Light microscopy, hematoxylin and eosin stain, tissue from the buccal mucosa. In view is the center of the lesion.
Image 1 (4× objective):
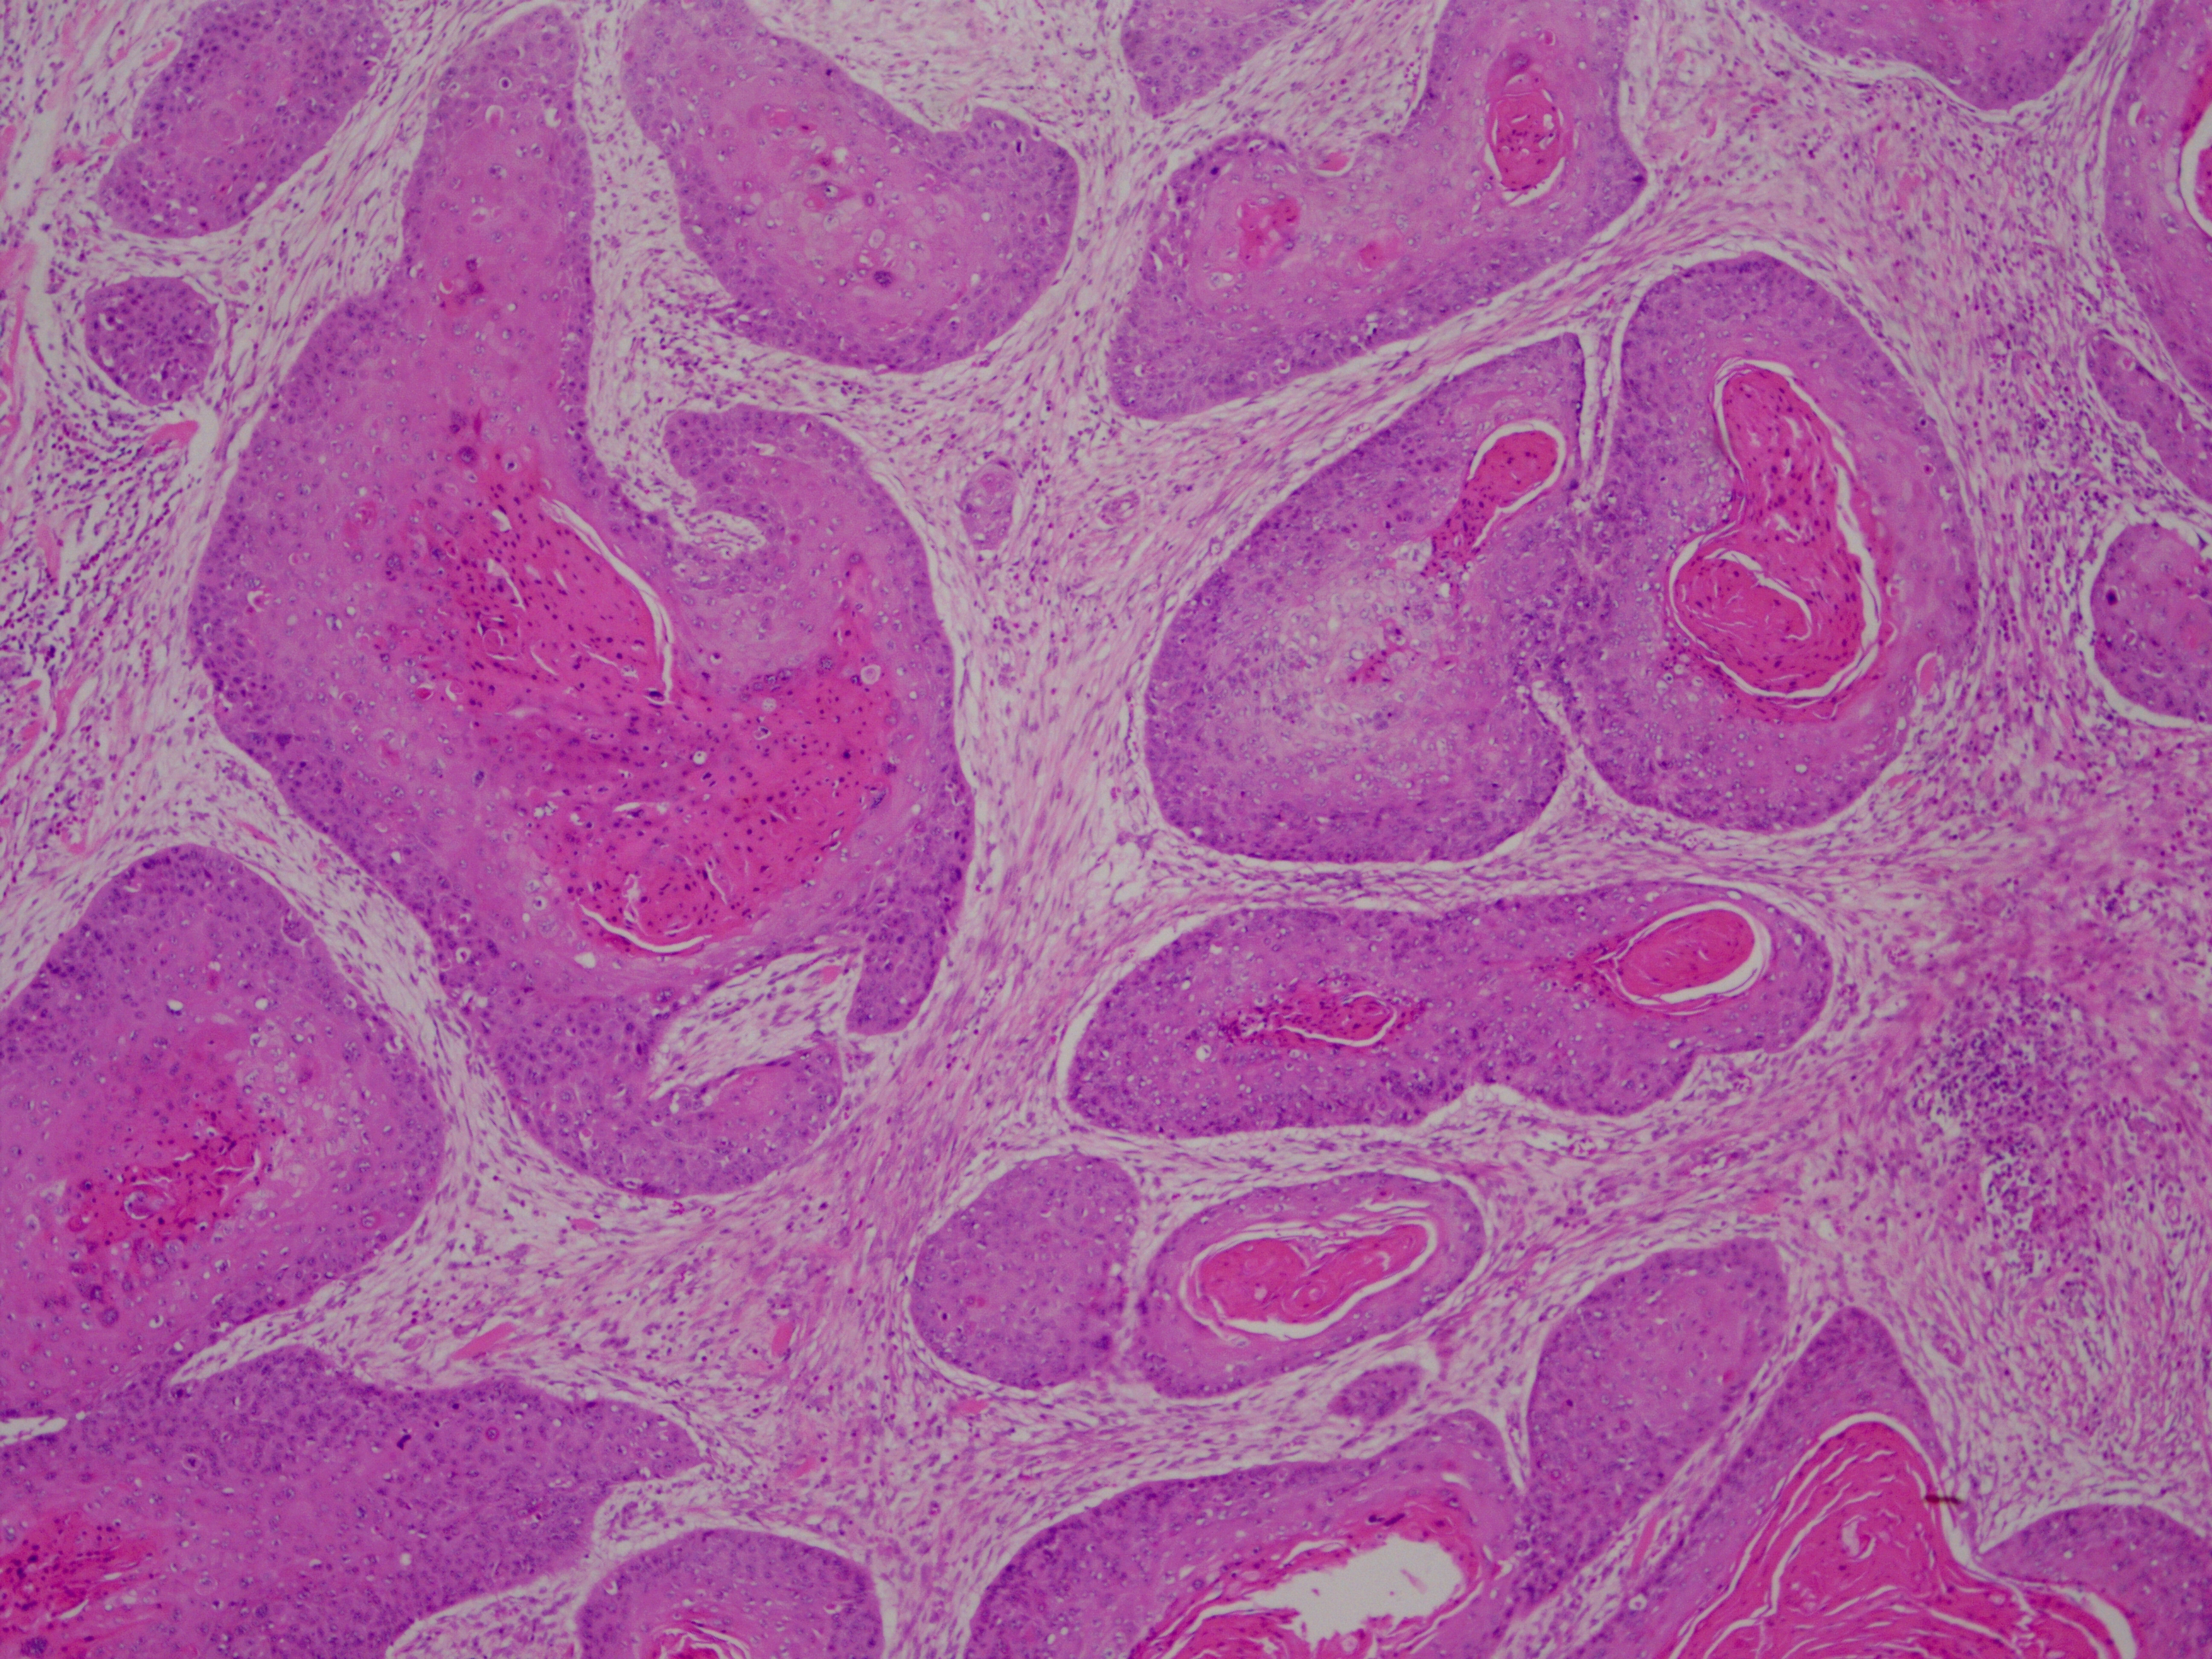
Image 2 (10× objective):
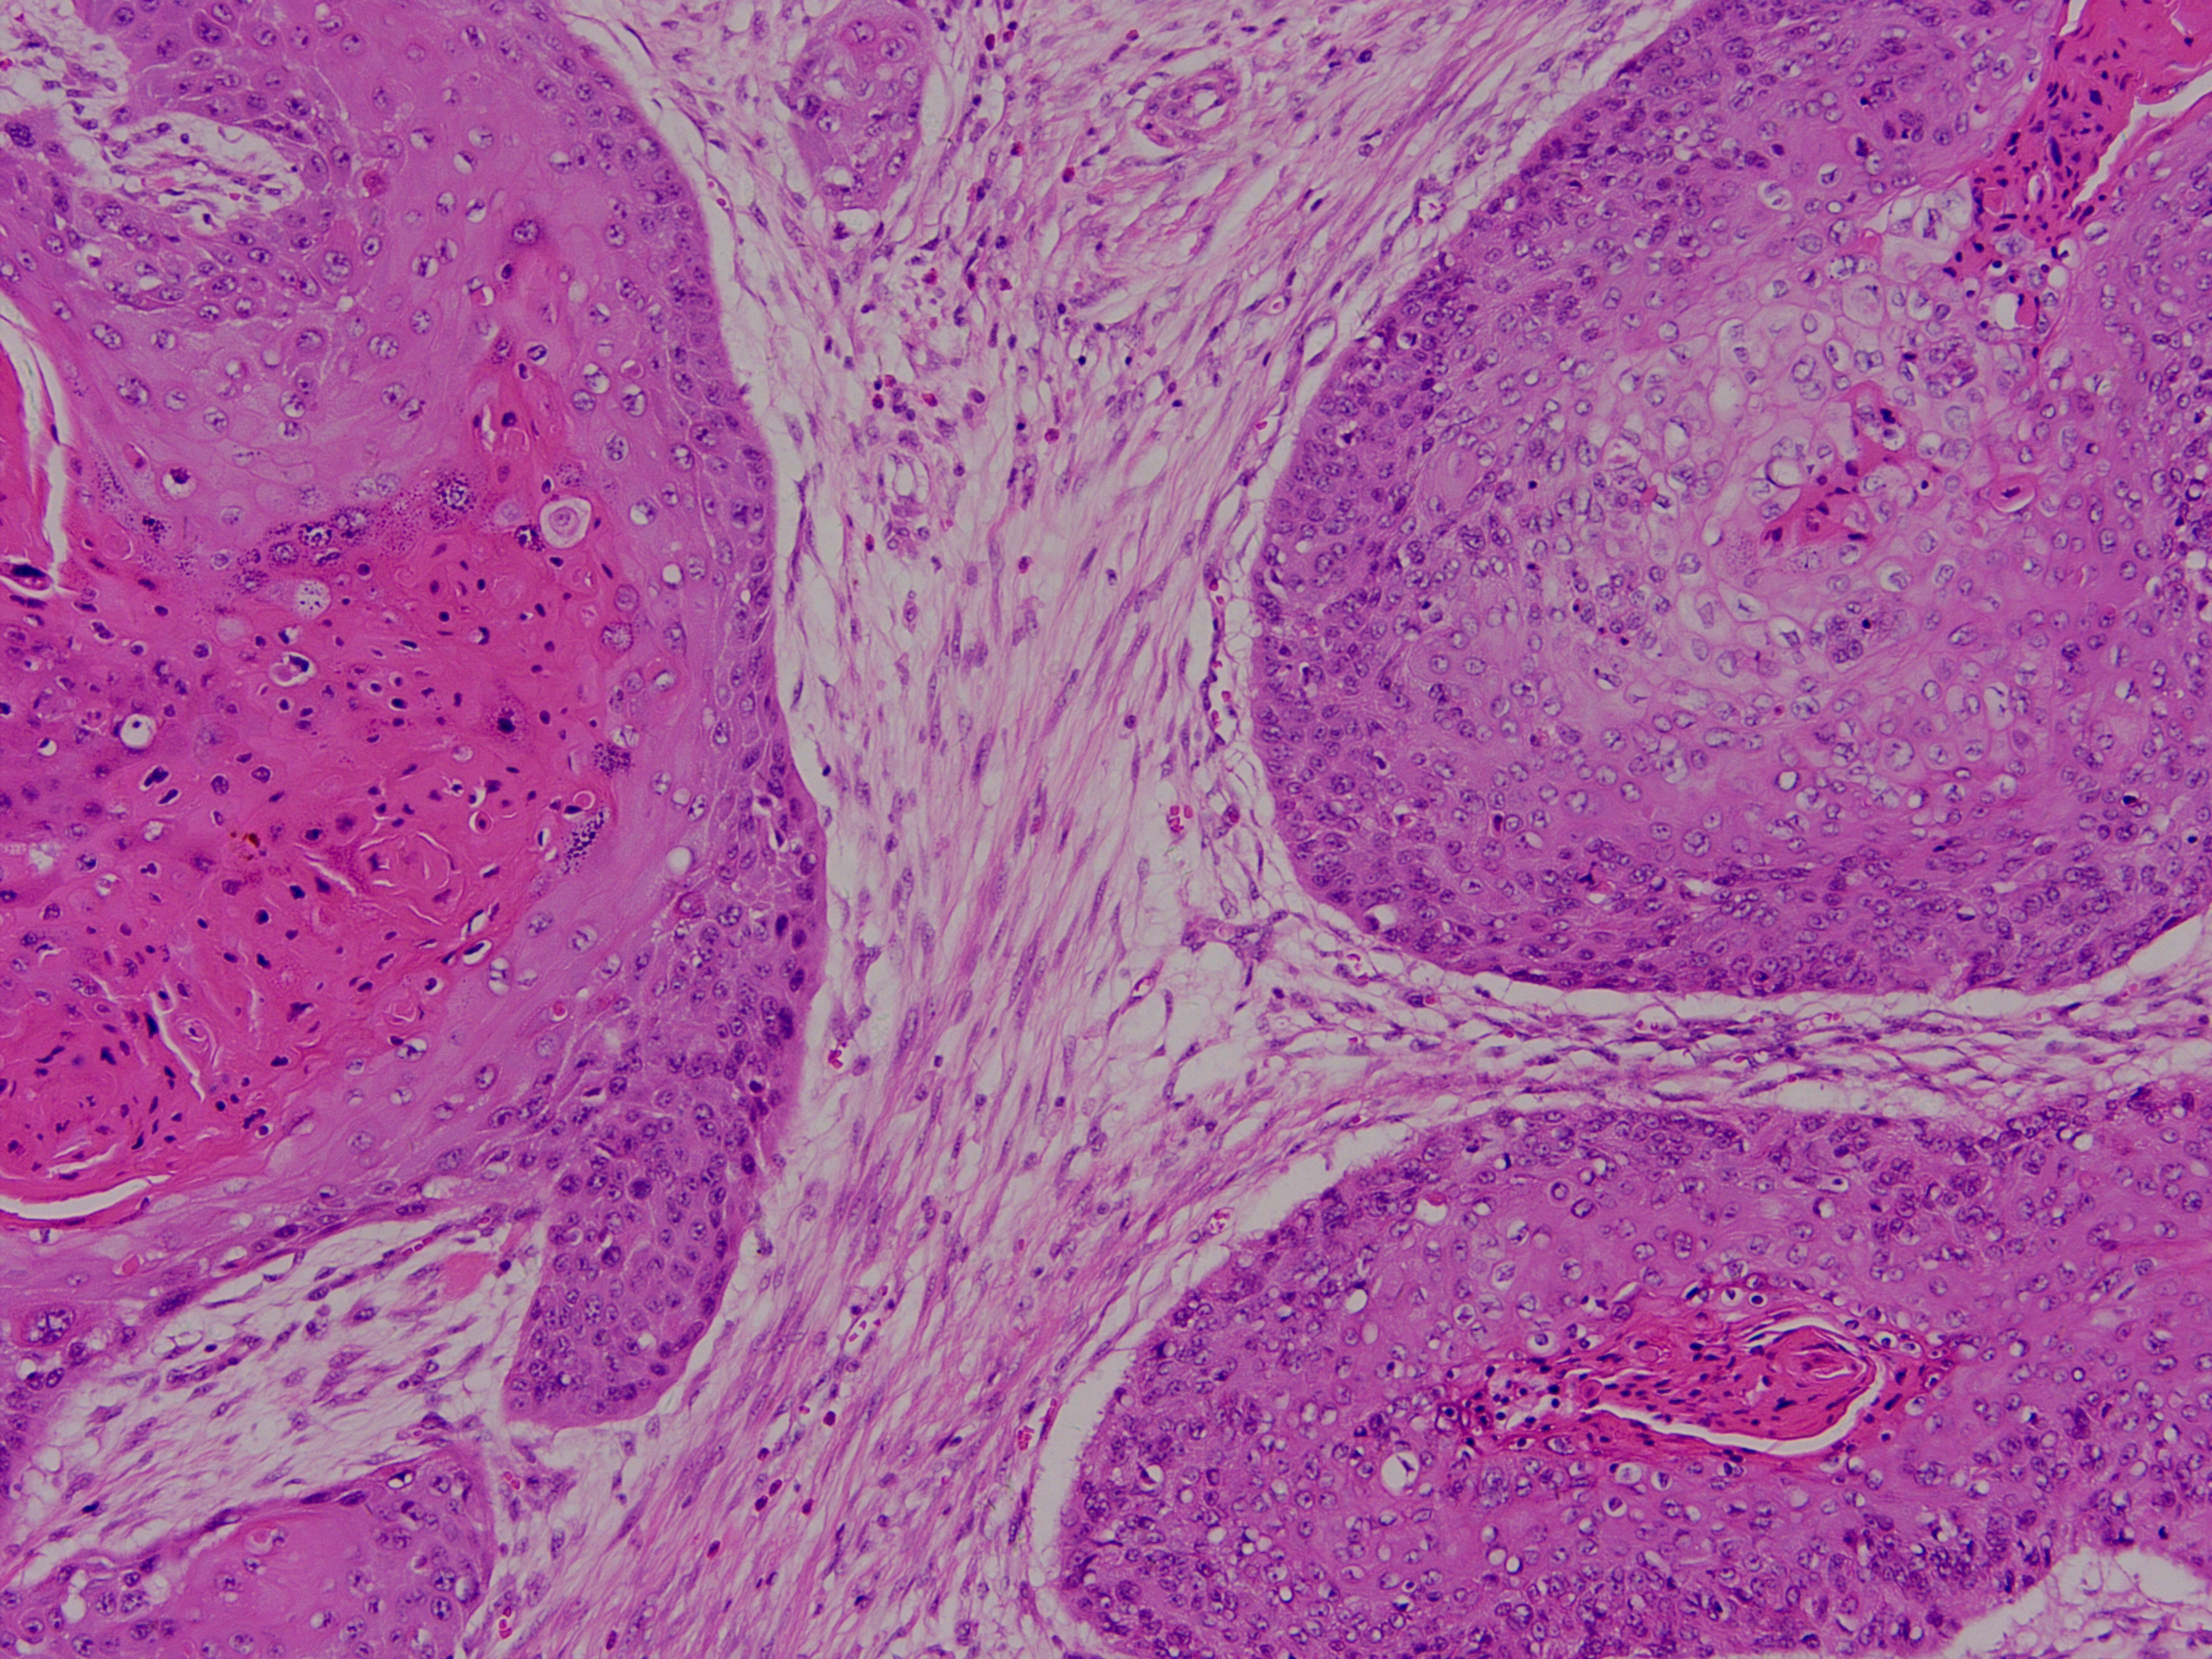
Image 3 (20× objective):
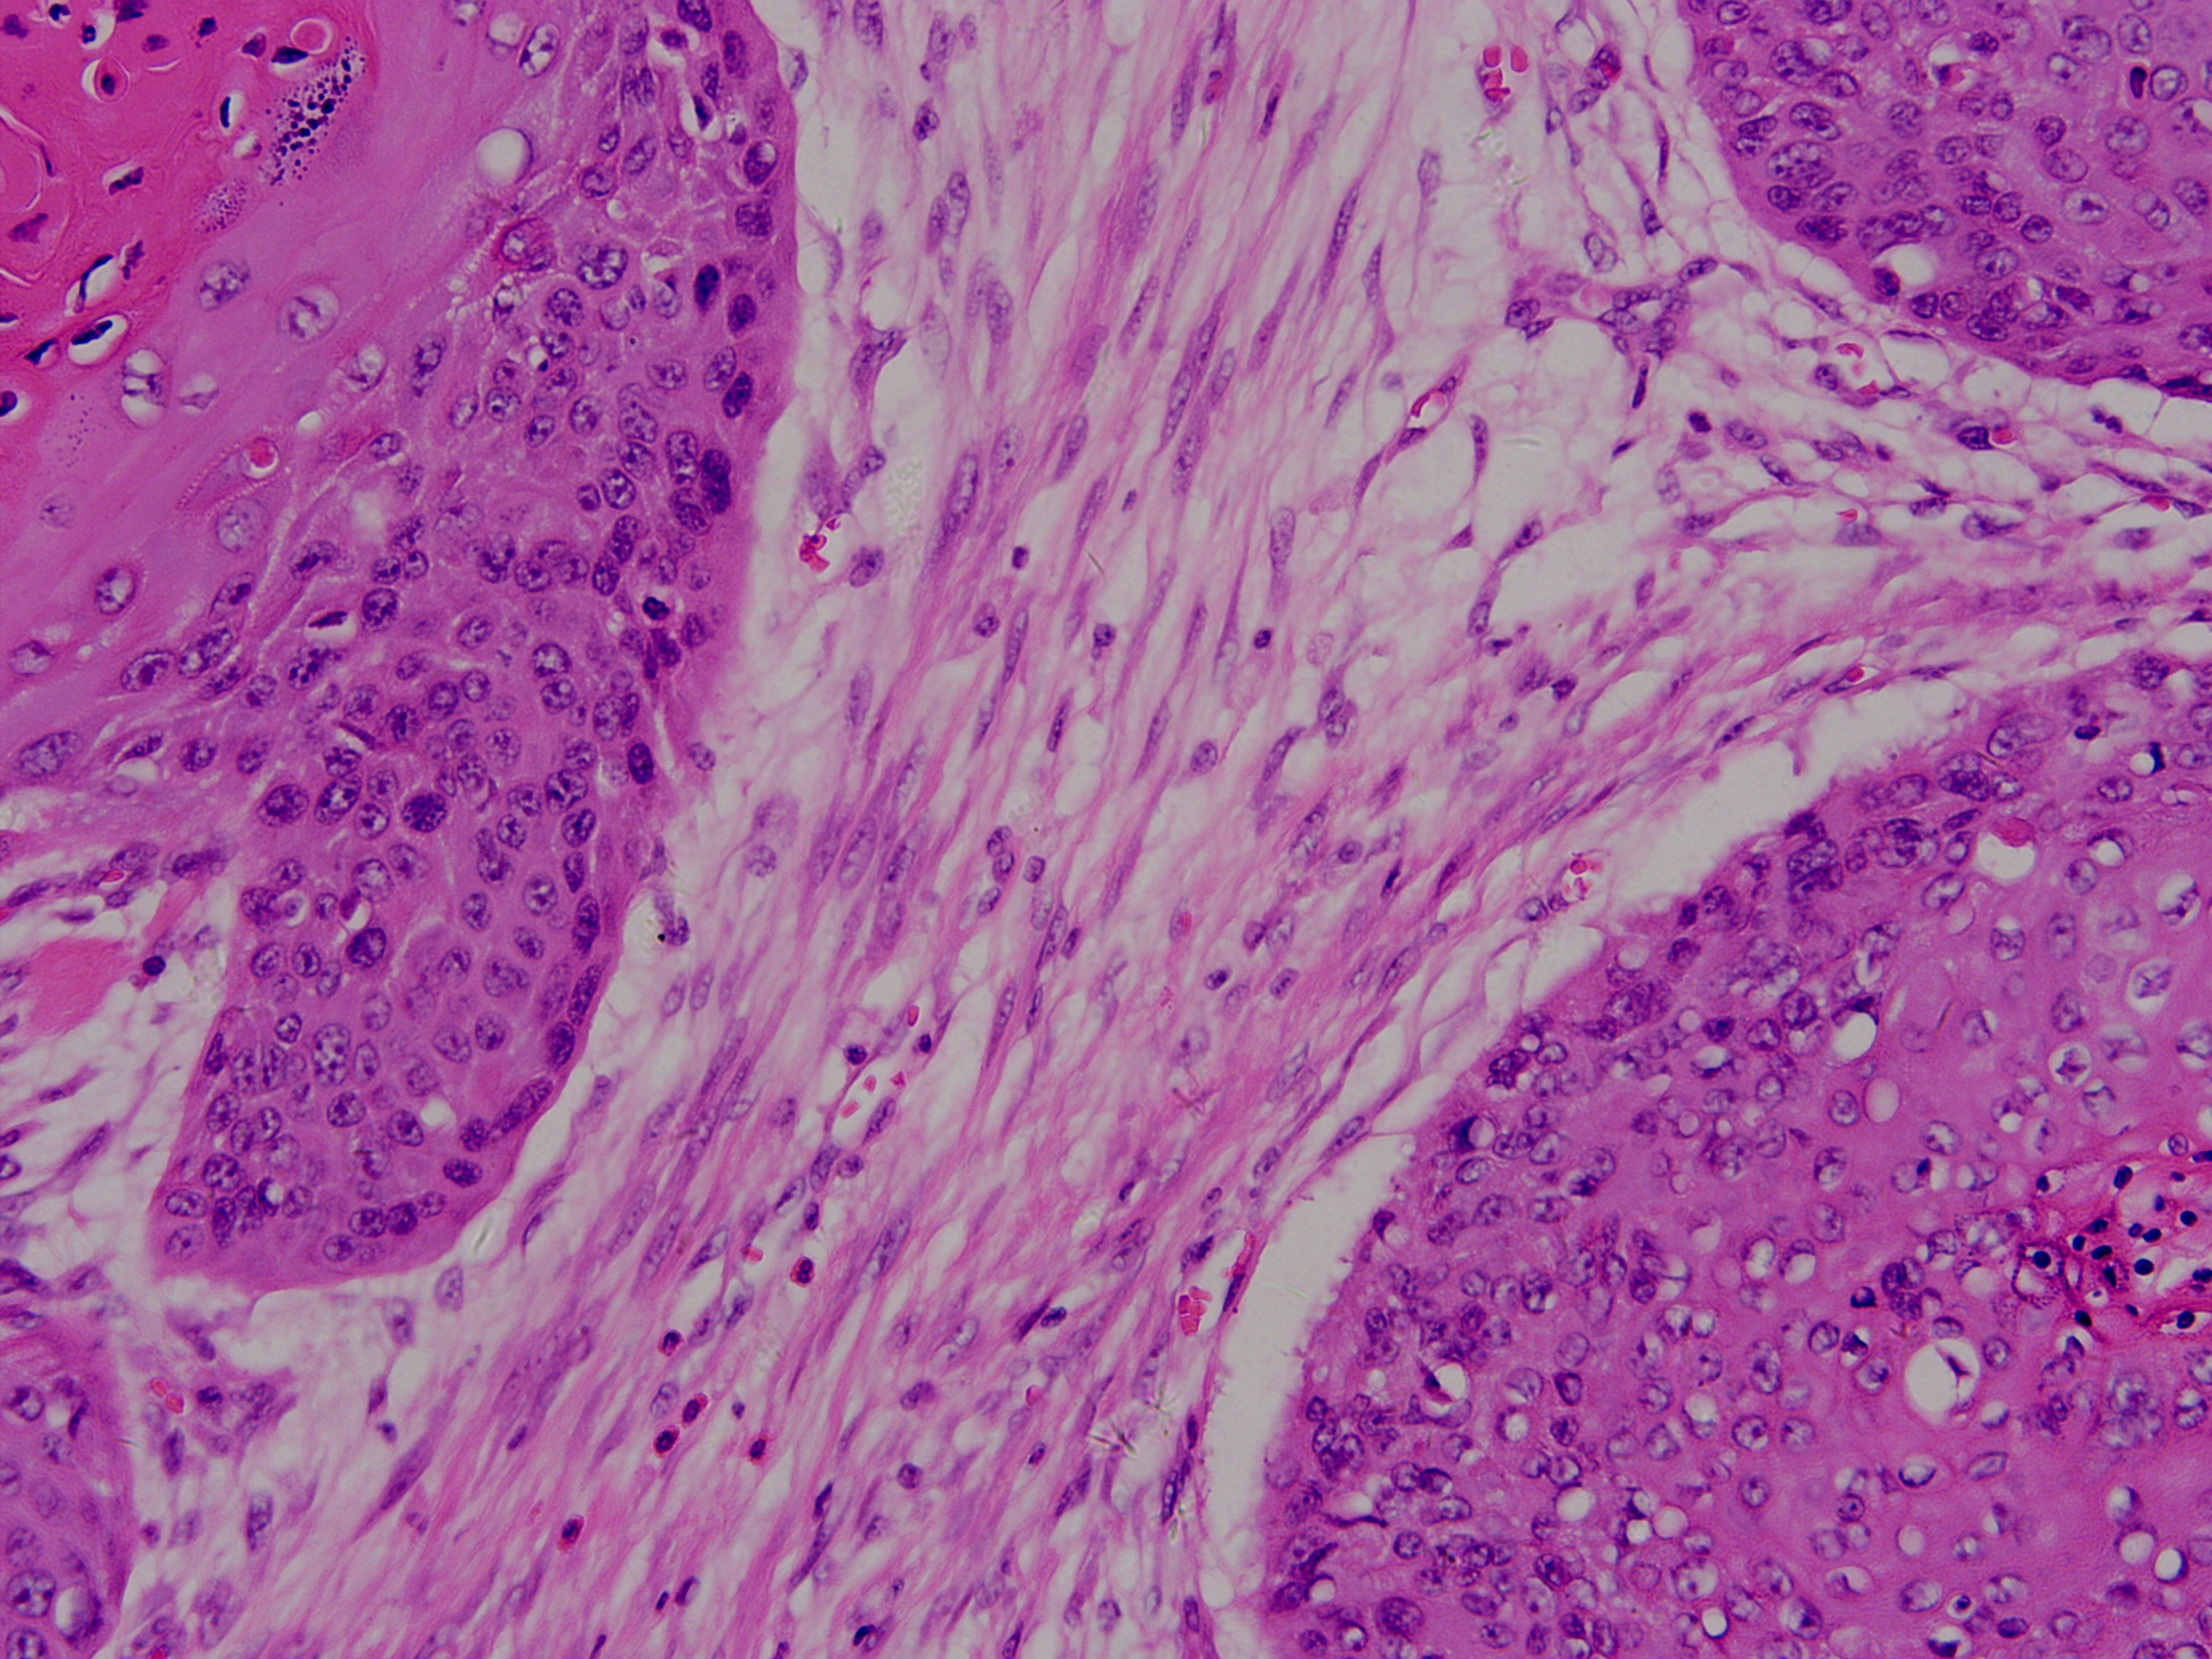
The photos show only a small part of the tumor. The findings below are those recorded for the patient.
Pathology gave a diagnosis of oral squamous cell carcinoma, well differentiated. There is no record of vascular invasion, perineural invasion (PNI) or metastasis to head and neck lymph nodes. The surgical margin was recorded as clear of tumor.